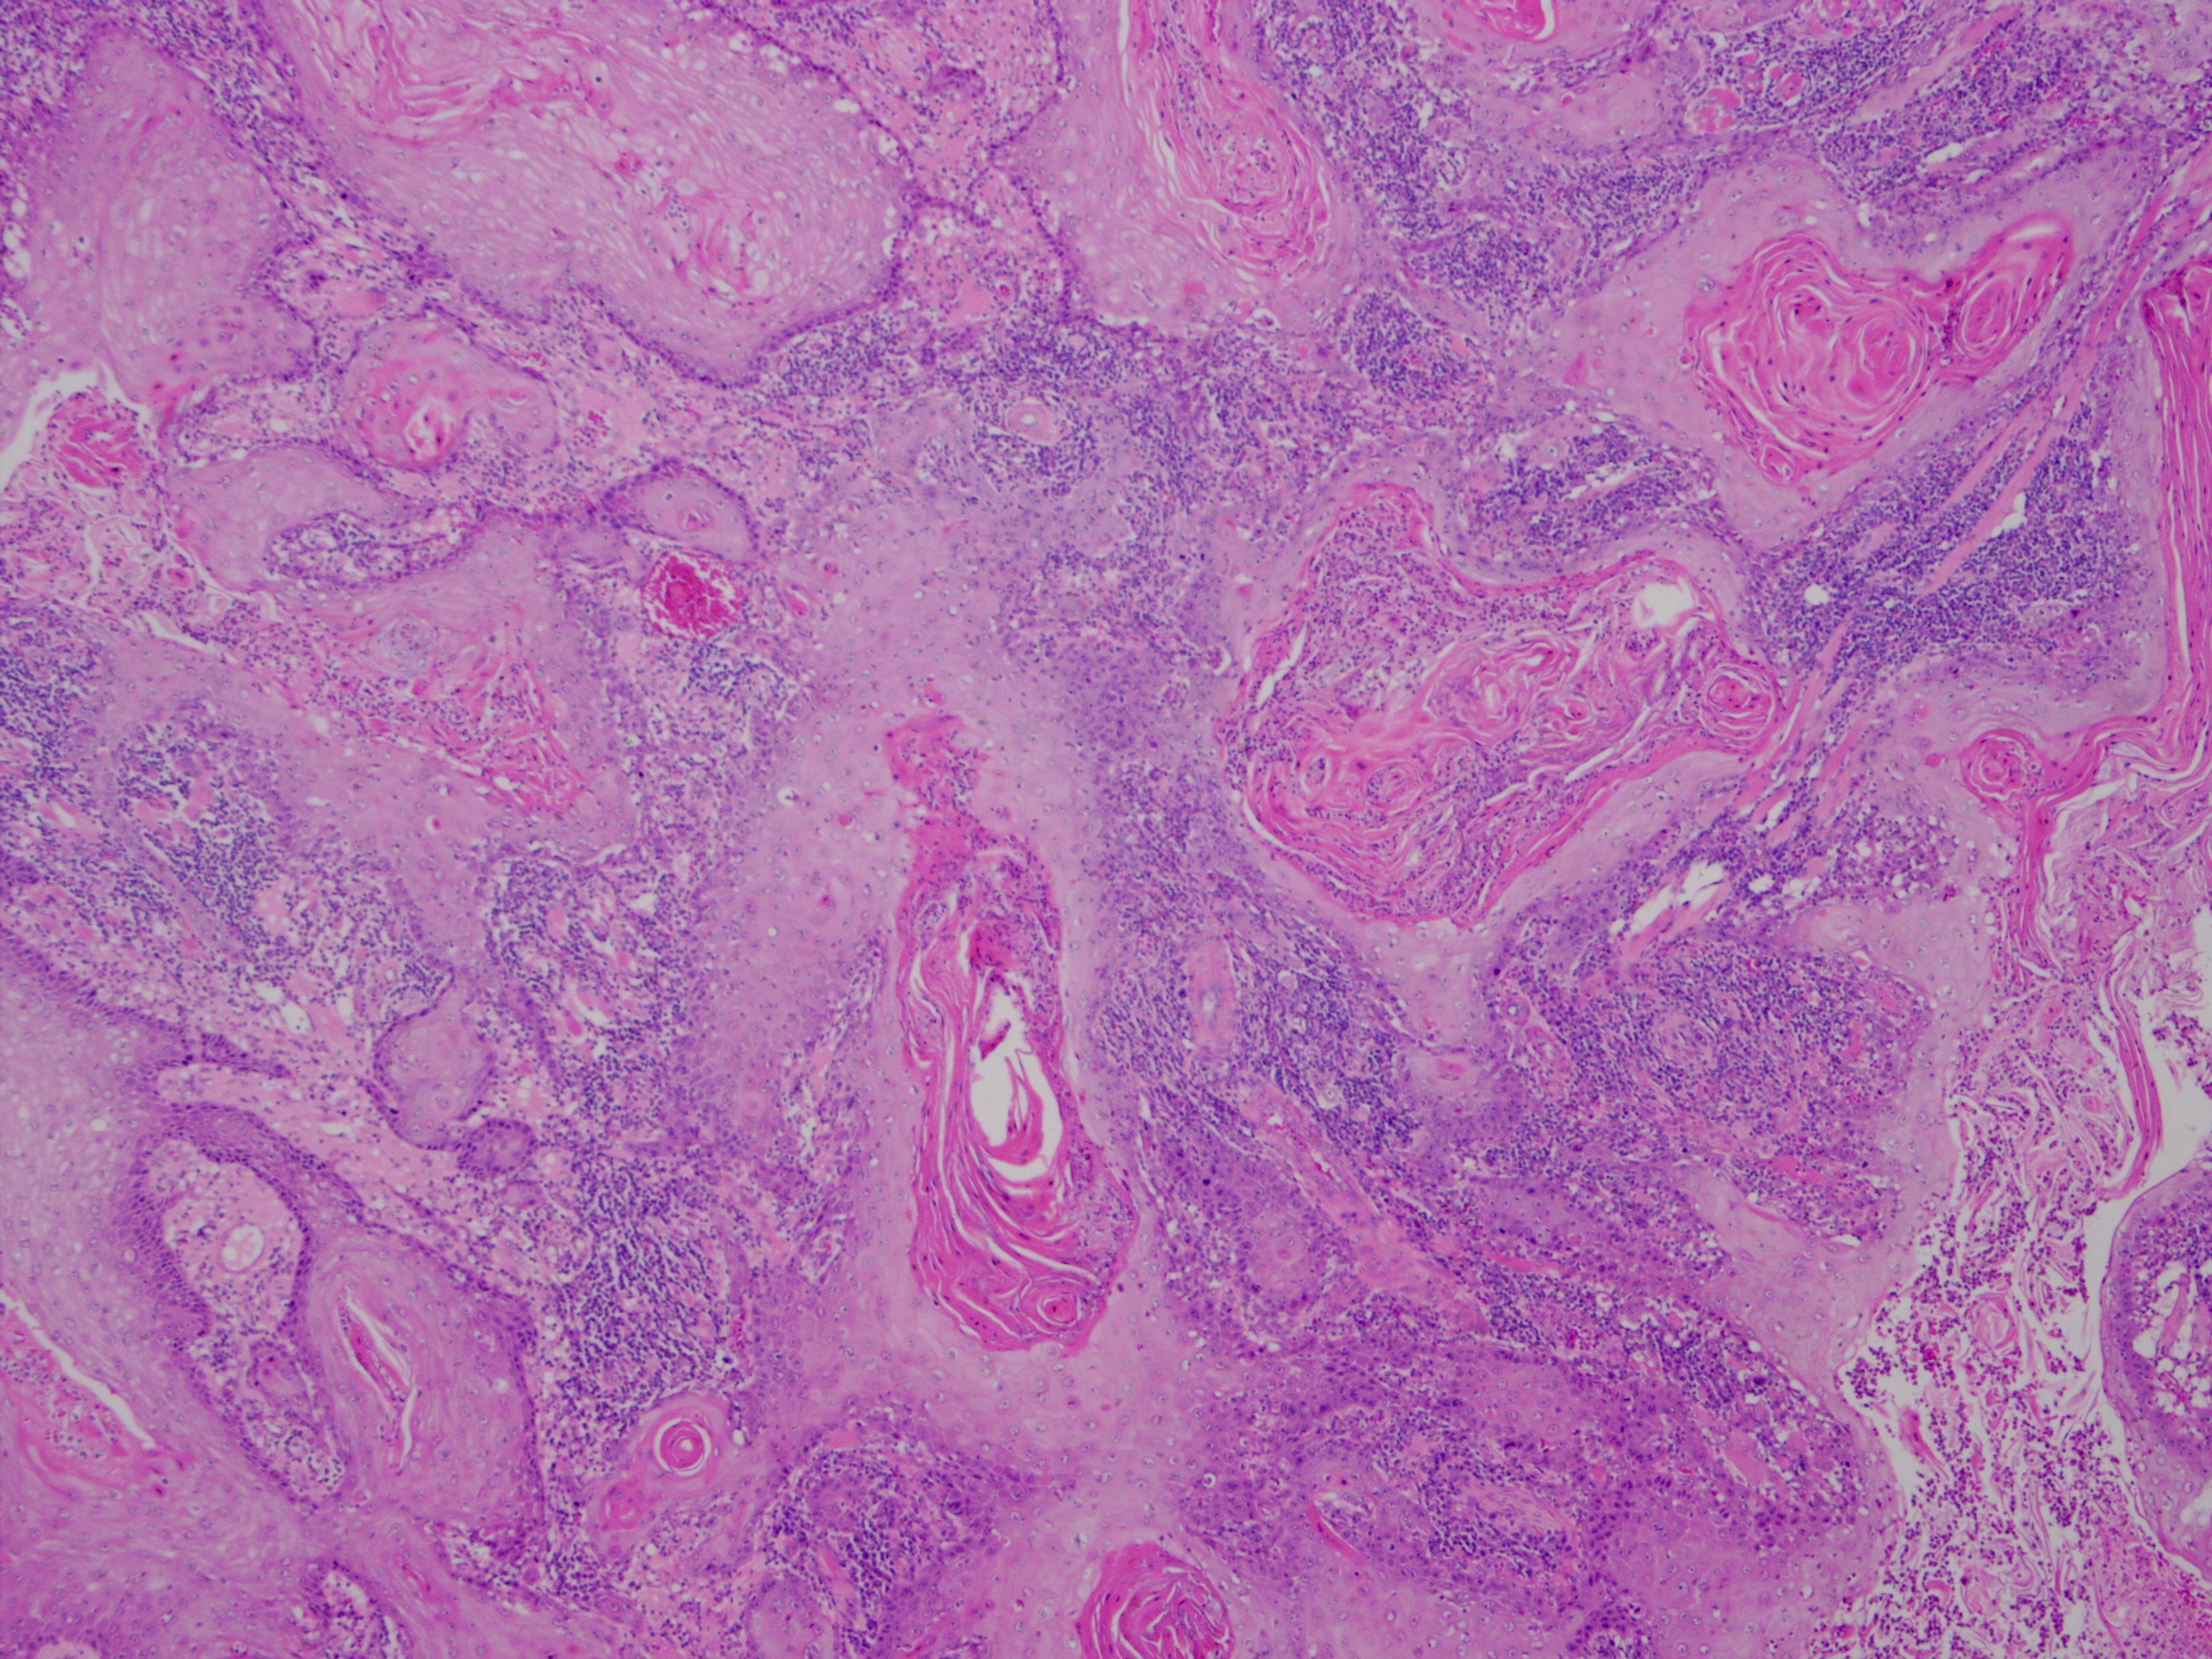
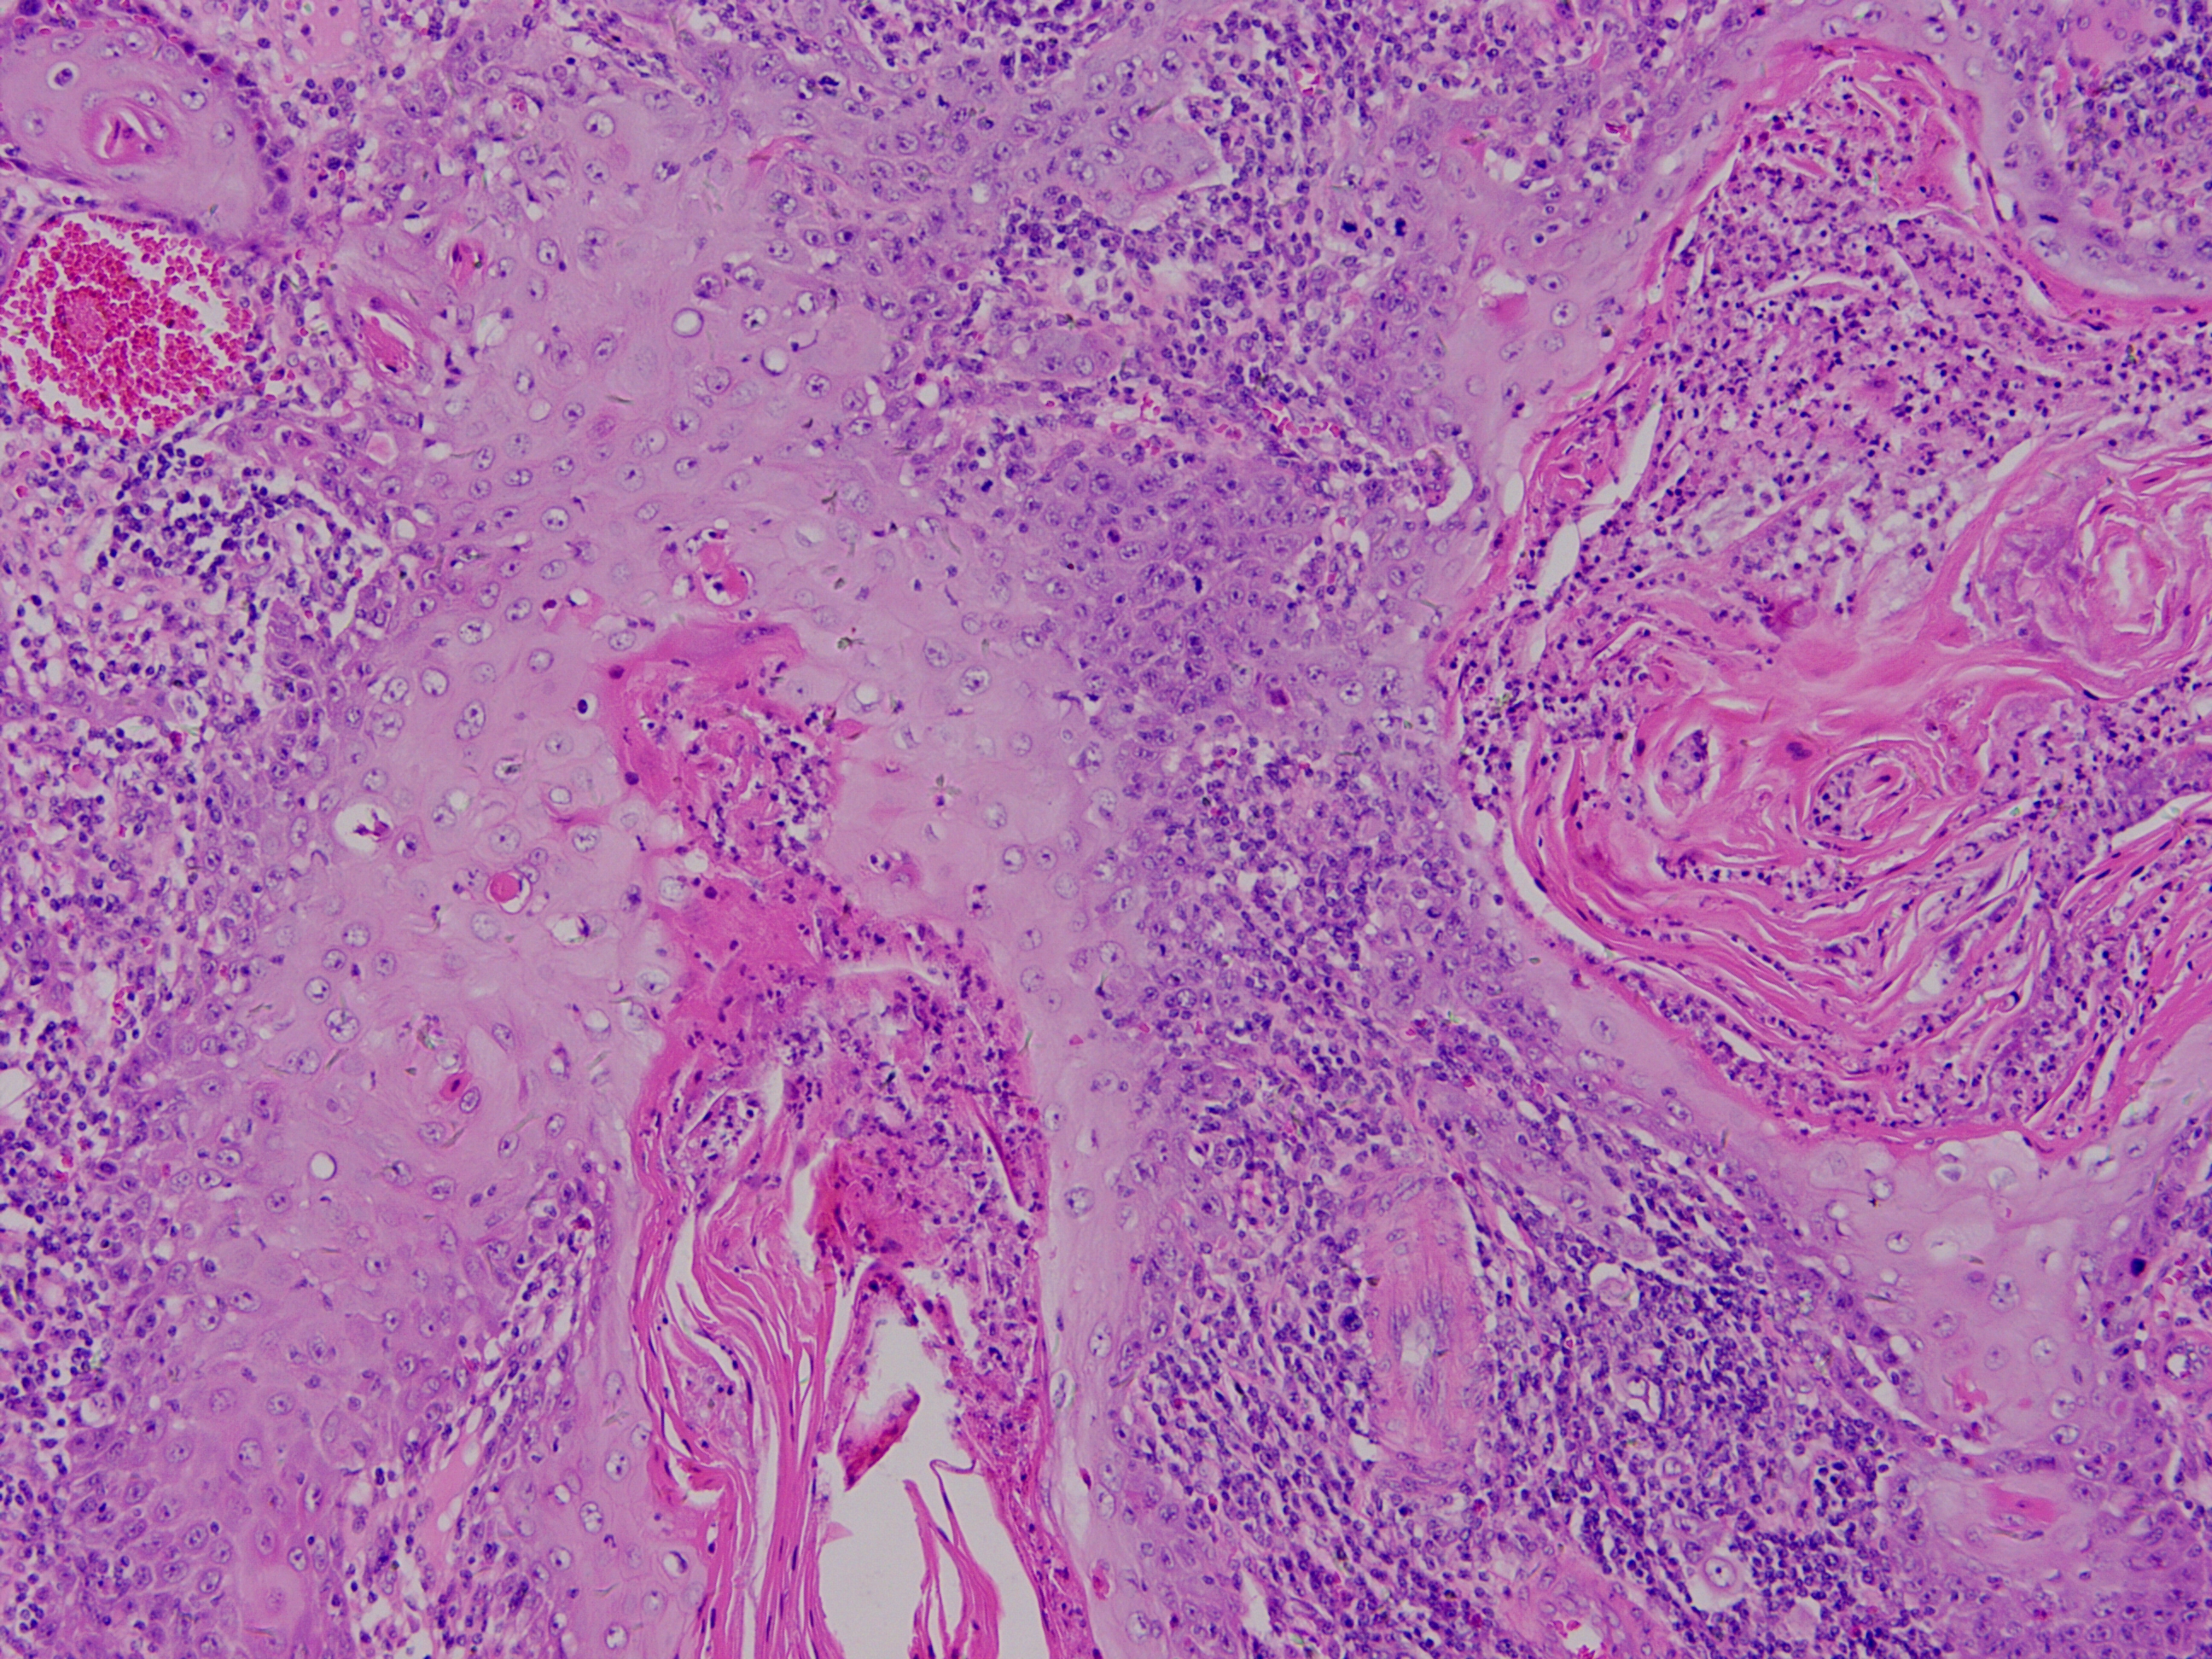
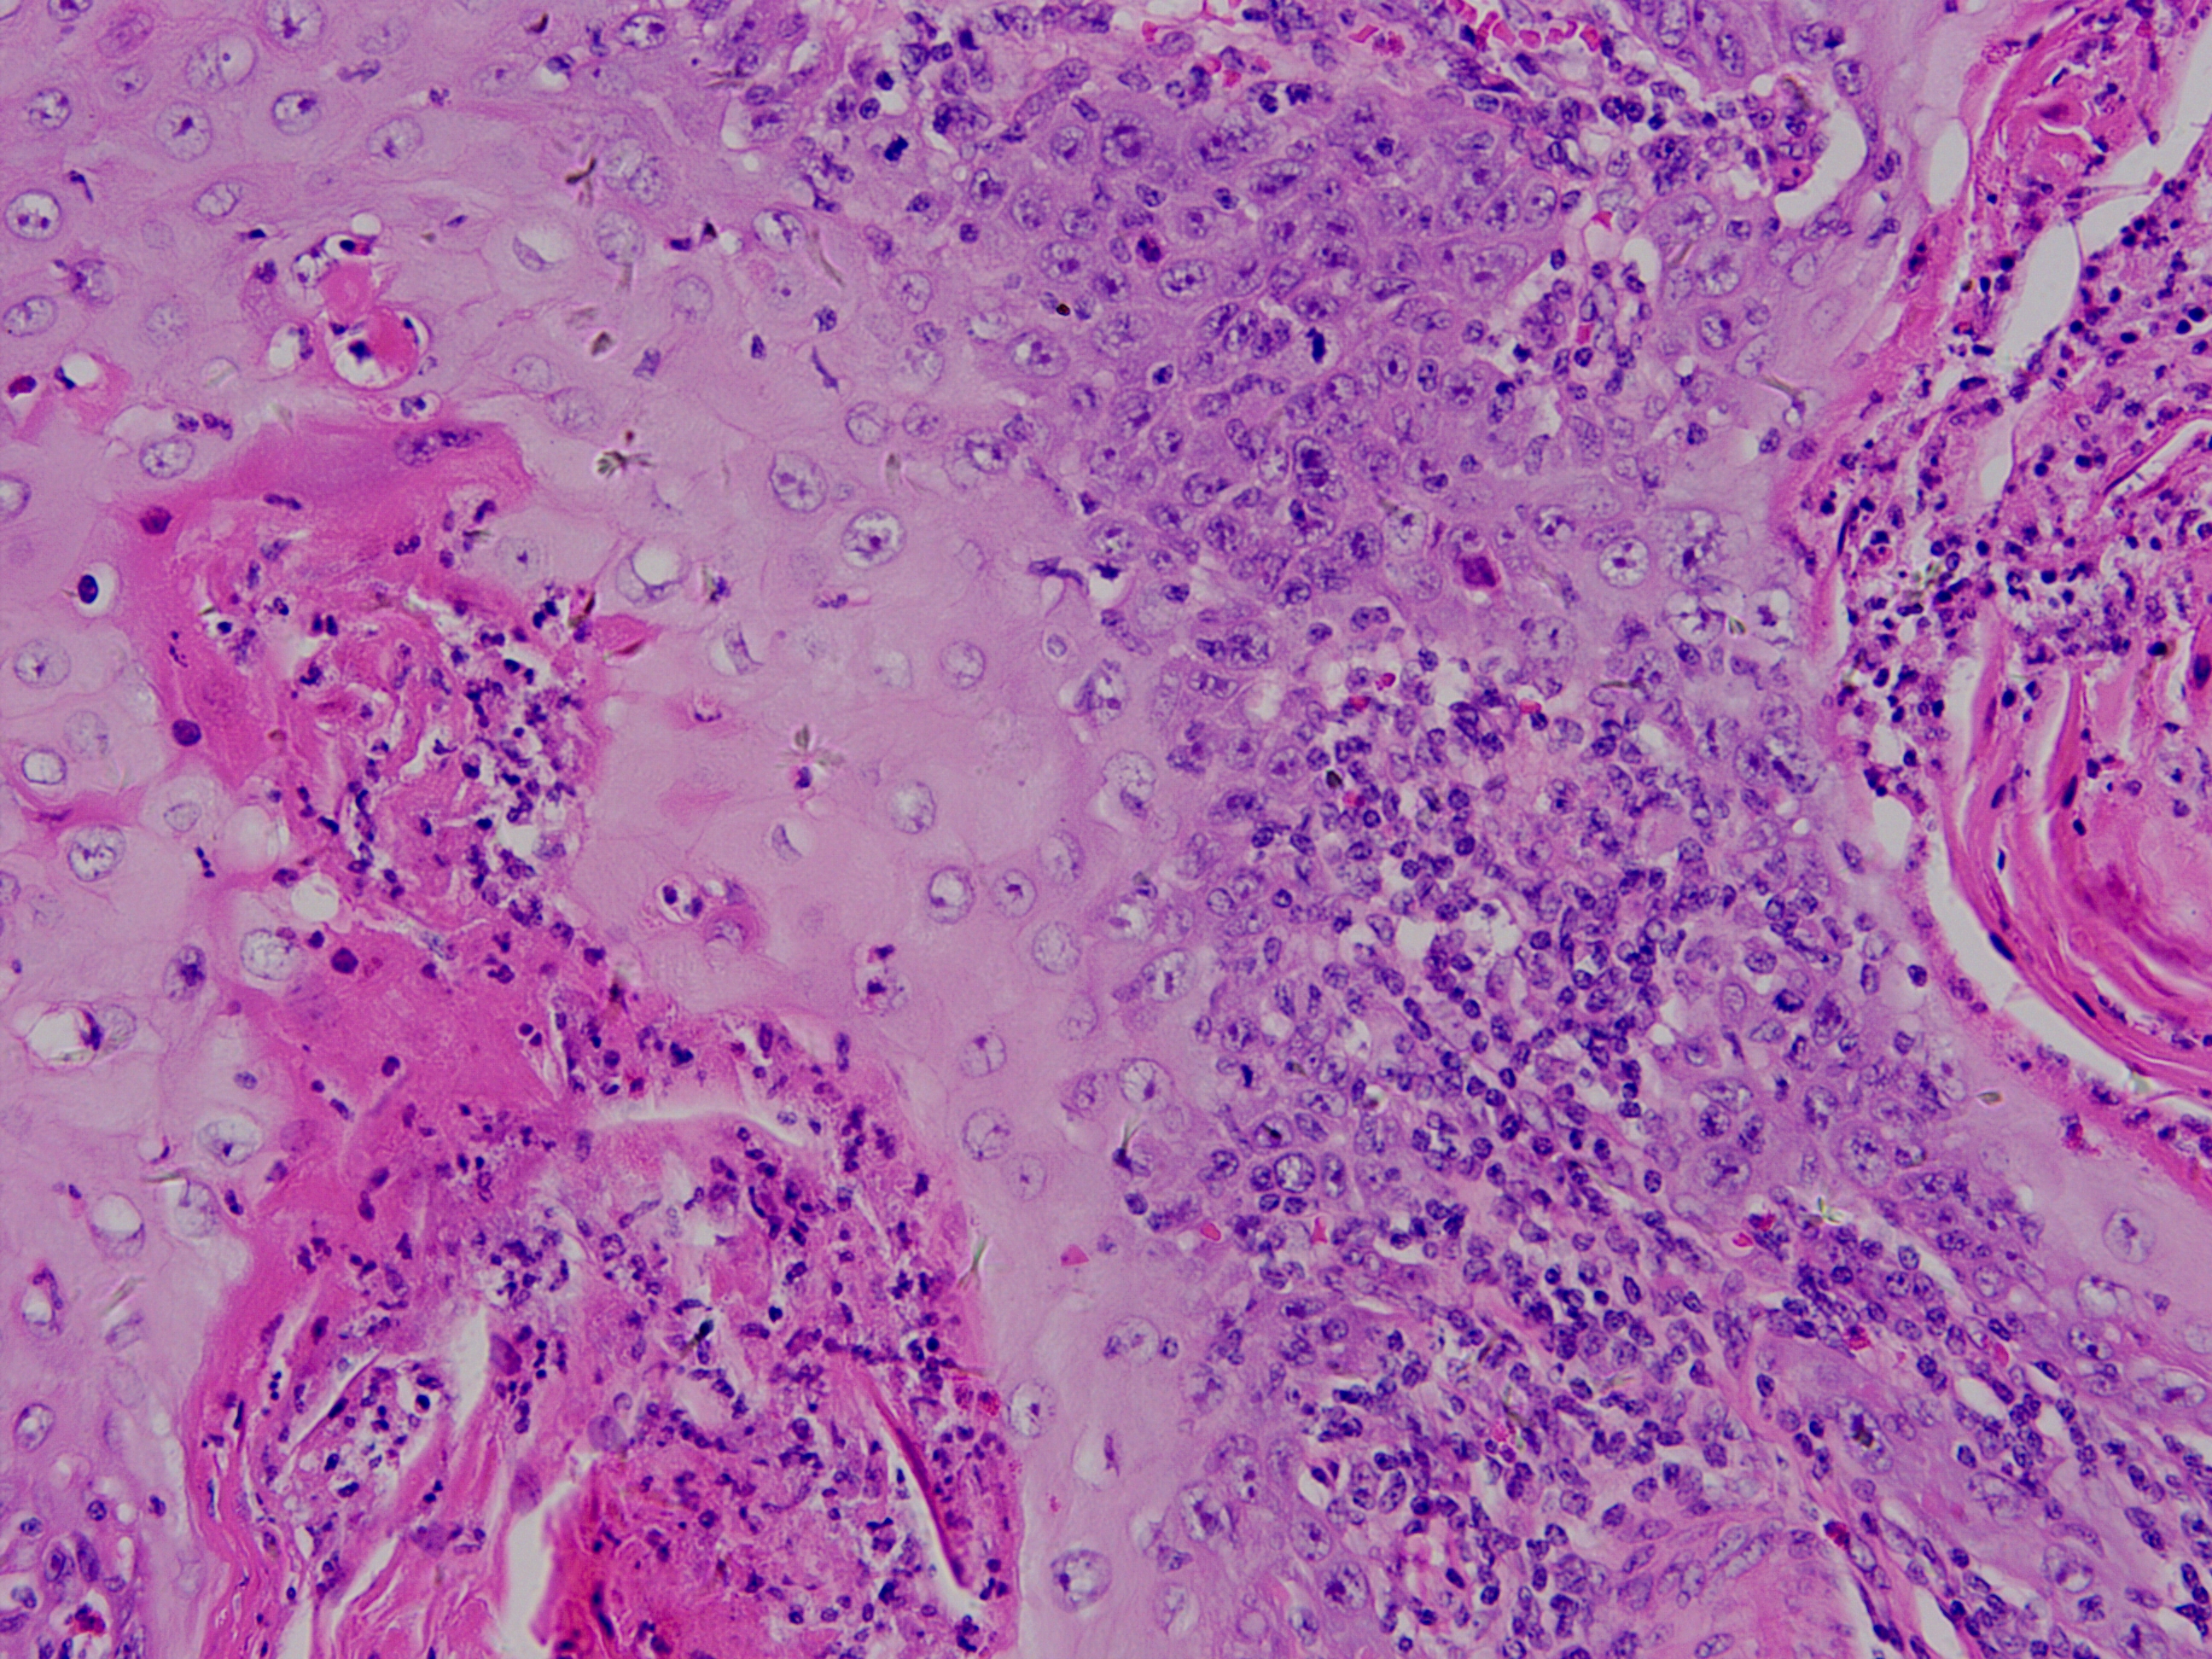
Hematoxylin and eosin section from the tongue, with the center of the lesion photographed through the microscope at original magnifications of x40, x100 and x200, in that order.
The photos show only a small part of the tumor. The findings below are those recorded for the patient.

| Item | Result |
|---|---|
| Diagnosis | oral squamous cell carcinoma |
| Differentiation | well differentiated |
| Perineural invasion | not noted |
| Vascular invasion | not noted |
| Metastasis to head and neck lymph nodes | noted |
| Surgical margin | negative |